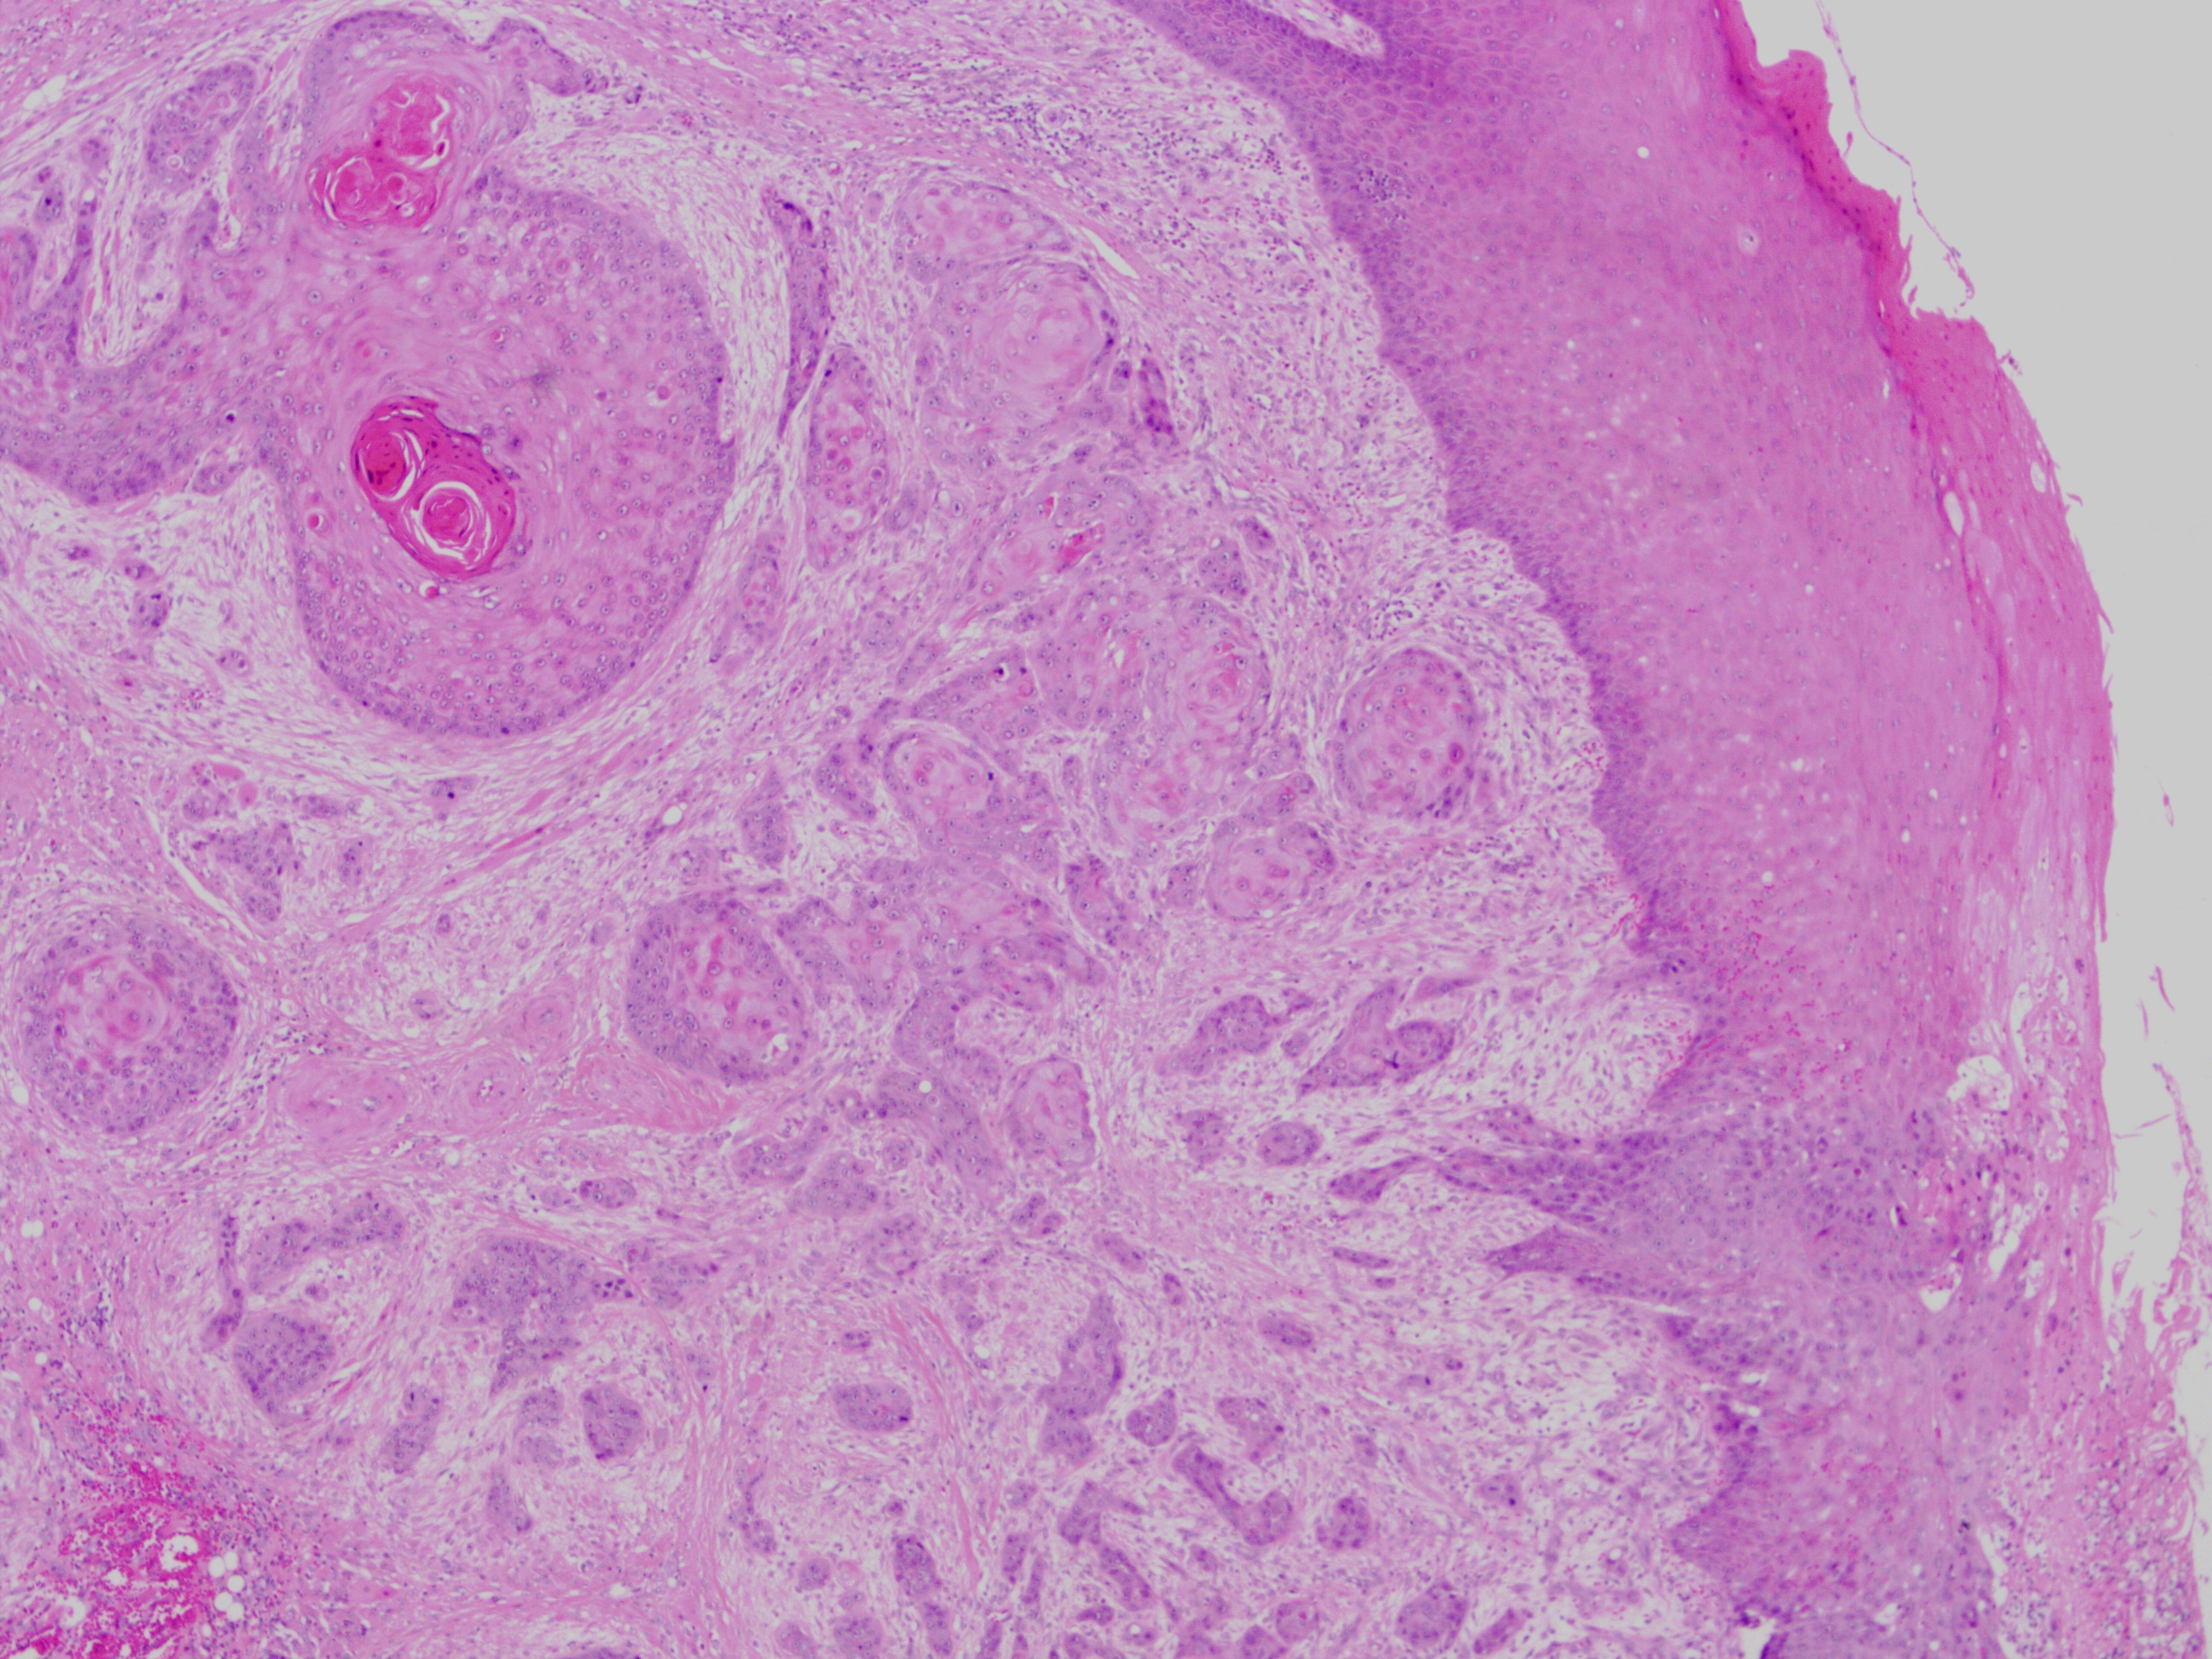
View 1: ×40.
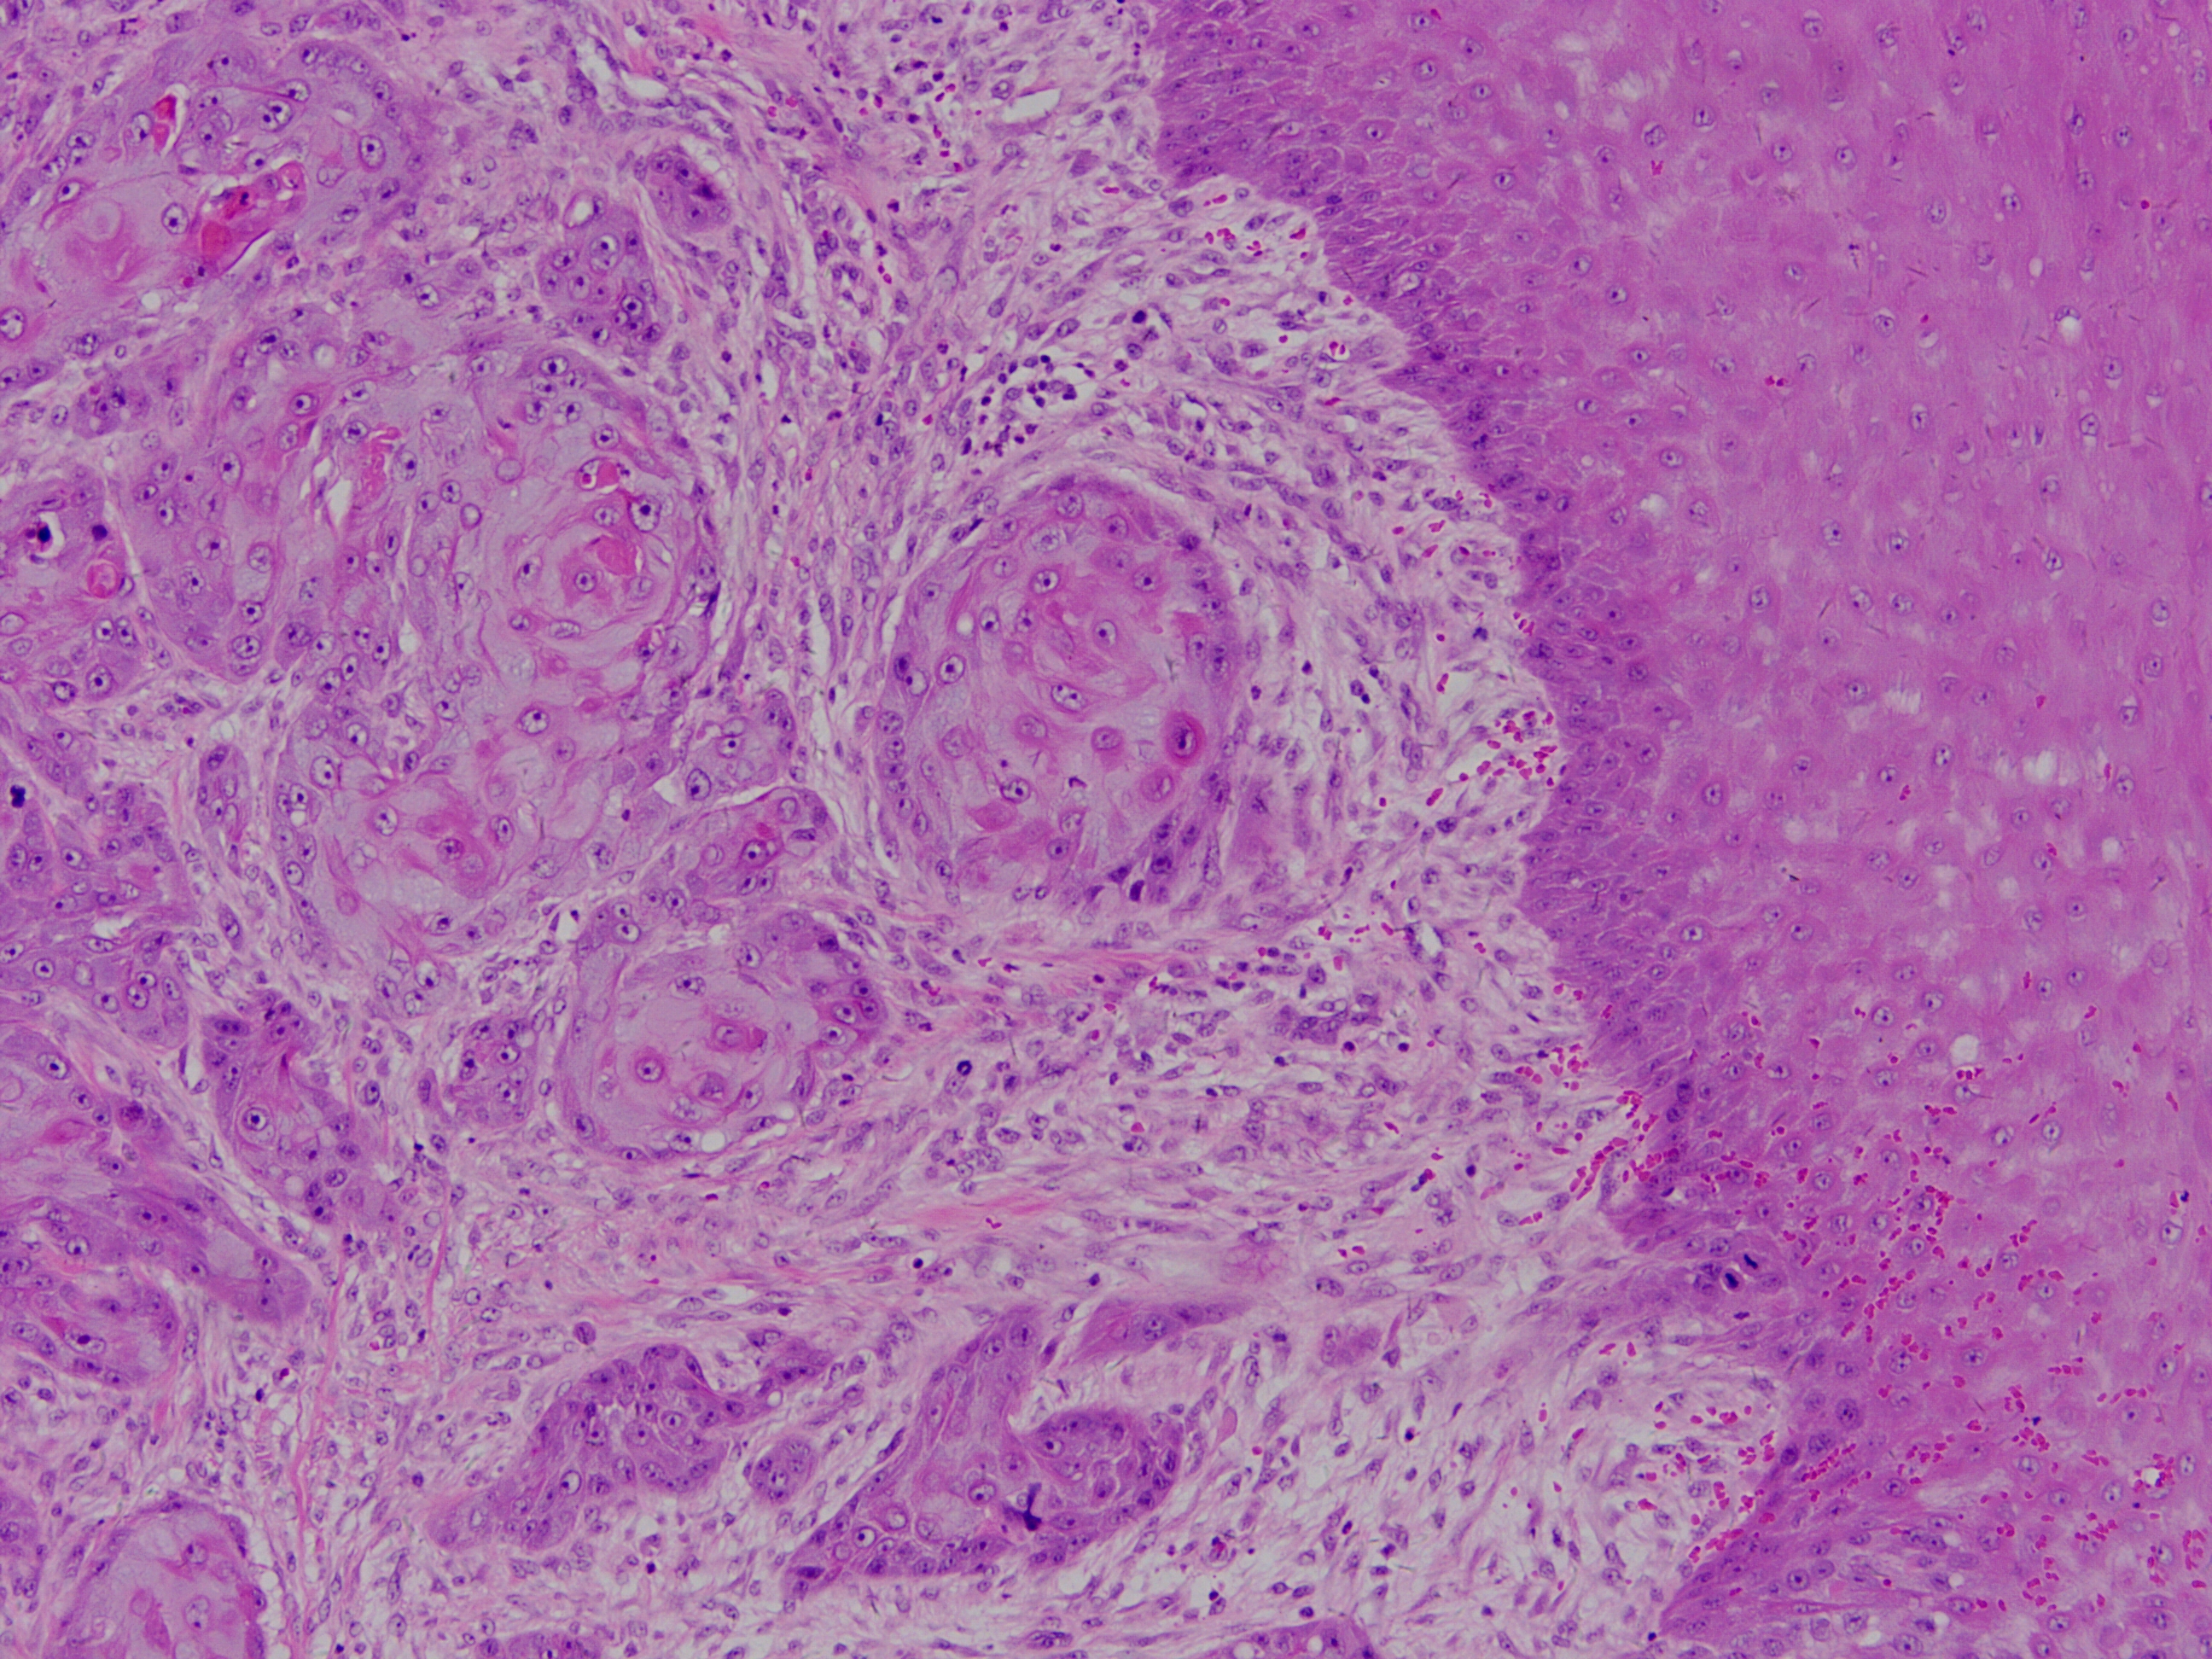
View 2: ×100.
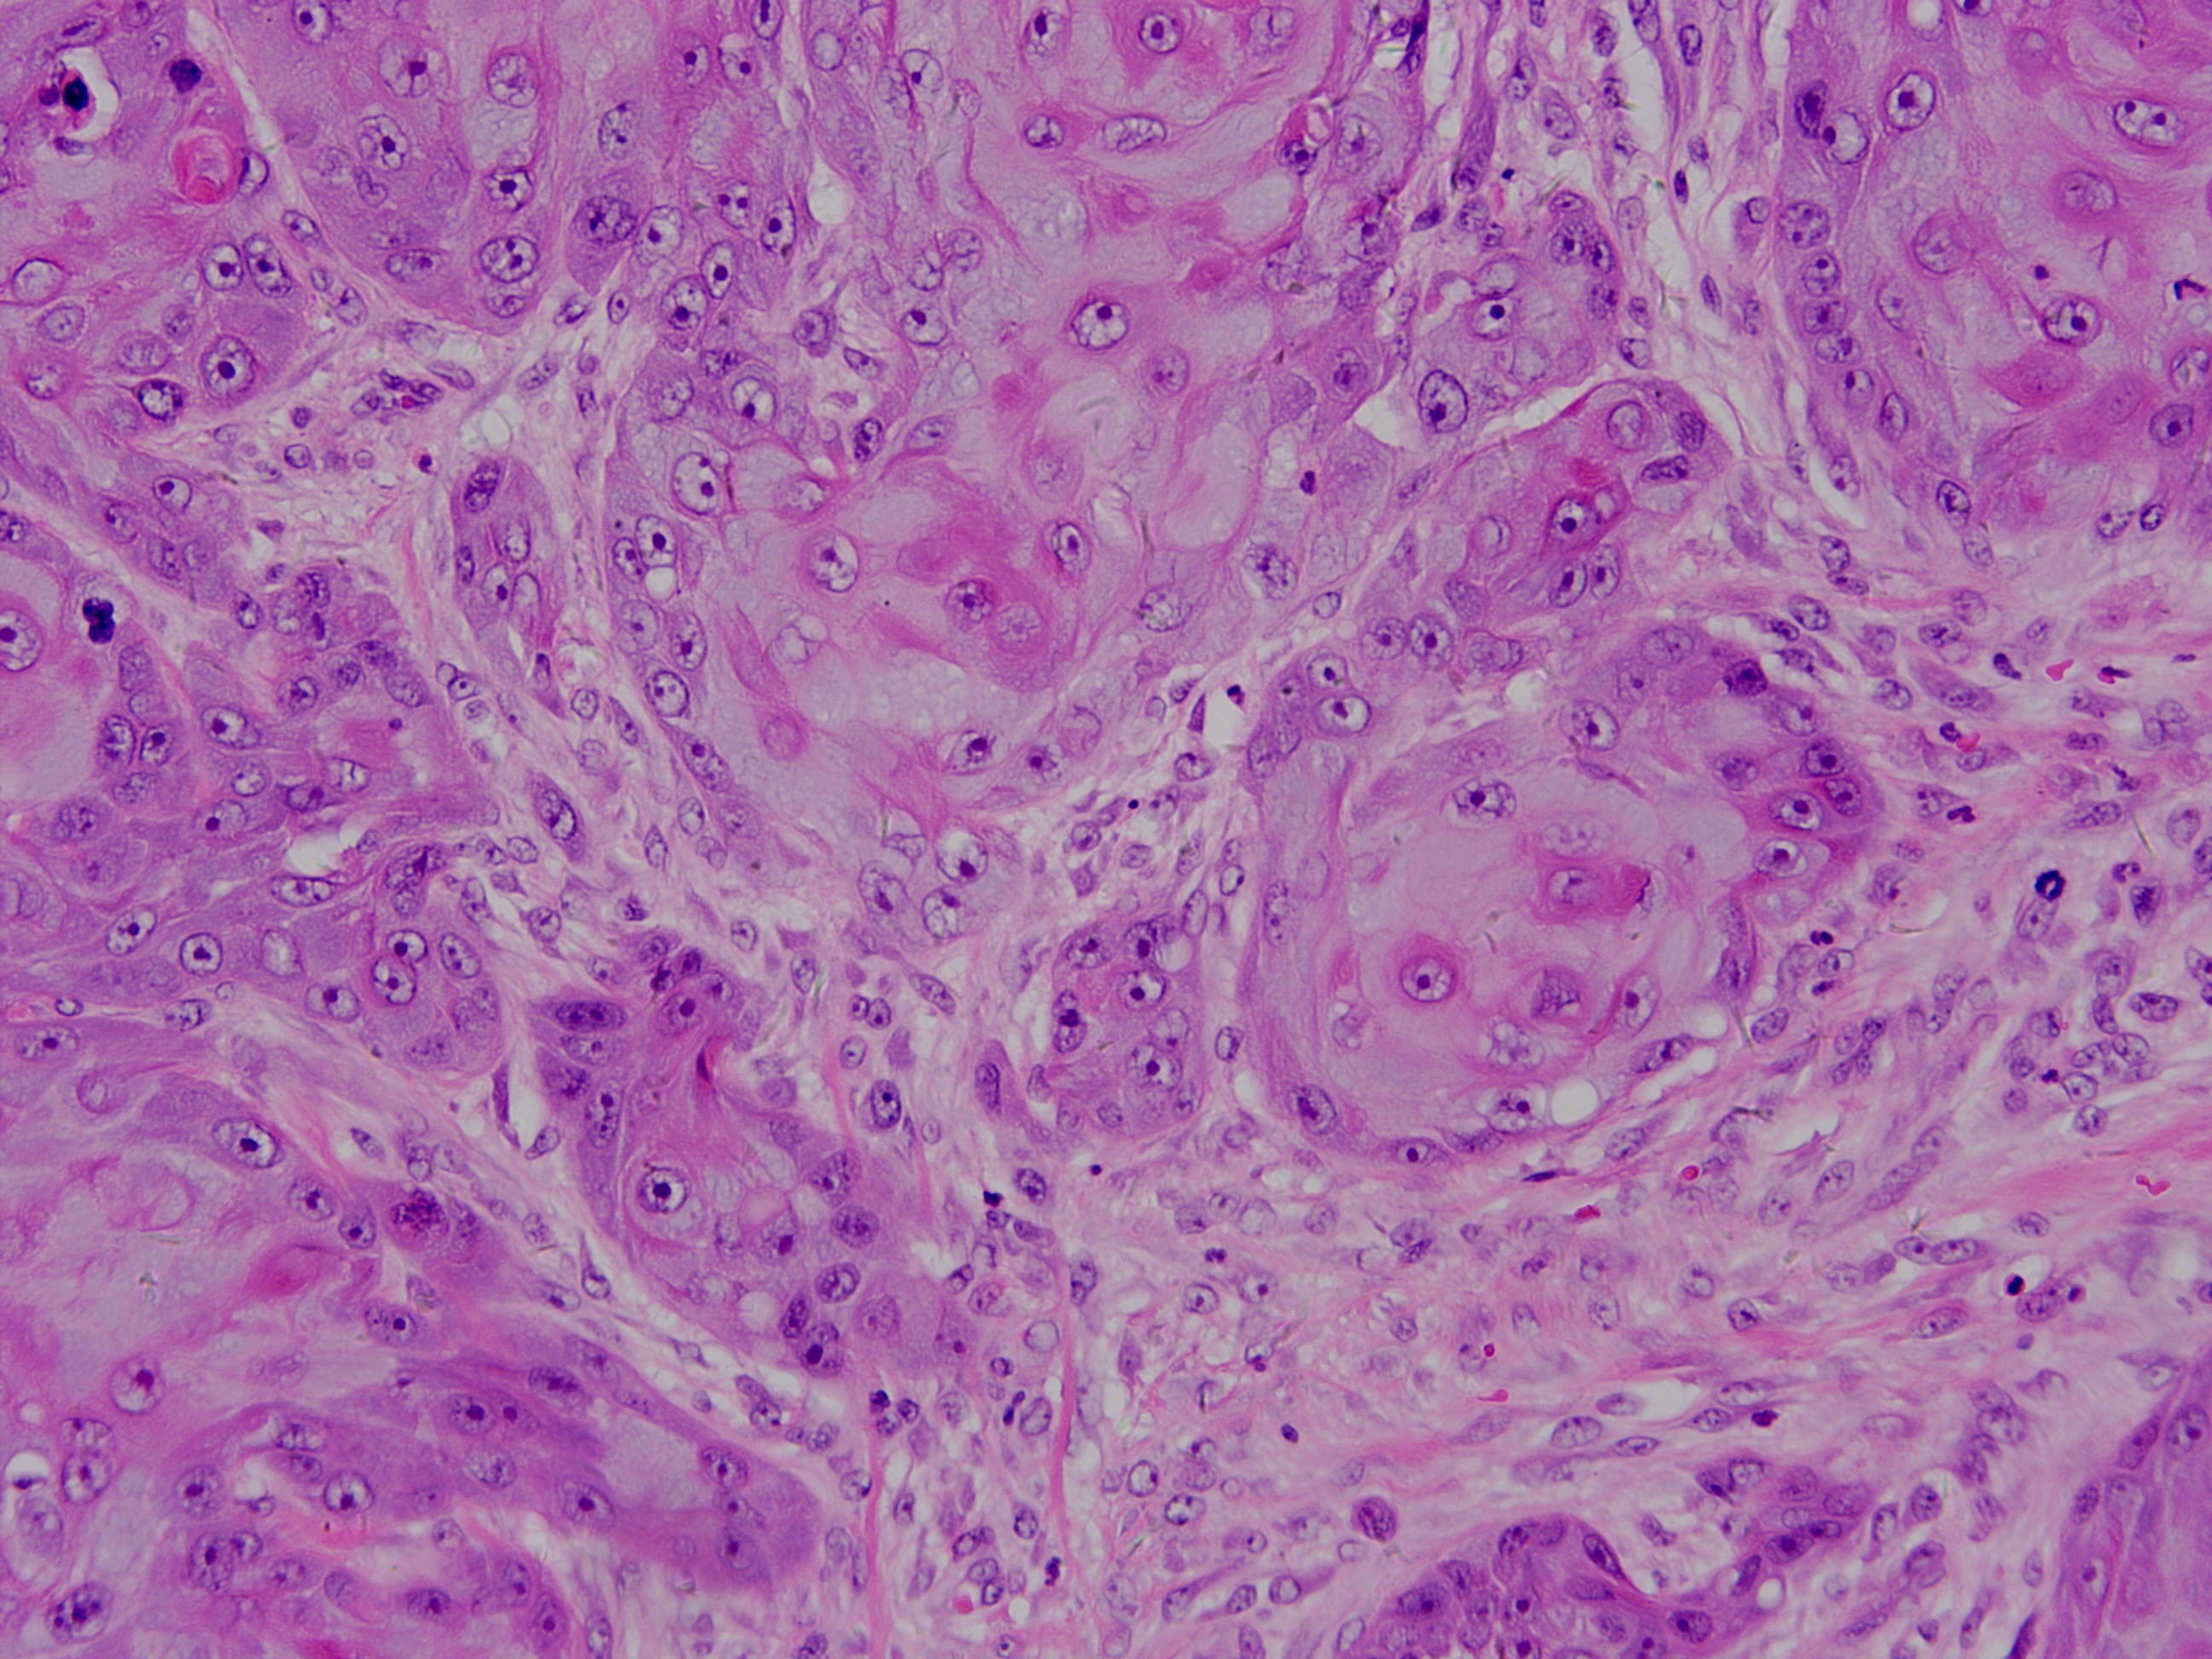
View 3: ×200.
Formalin-fixed, paraffin-embedded tissue from the tongue, stained with H&E; three microscope photos from the lesion.
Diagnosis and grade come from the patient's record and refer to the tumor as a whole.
Diagnosis: oral squamous cell carcinoma
Histologic grade: moderately differentiated